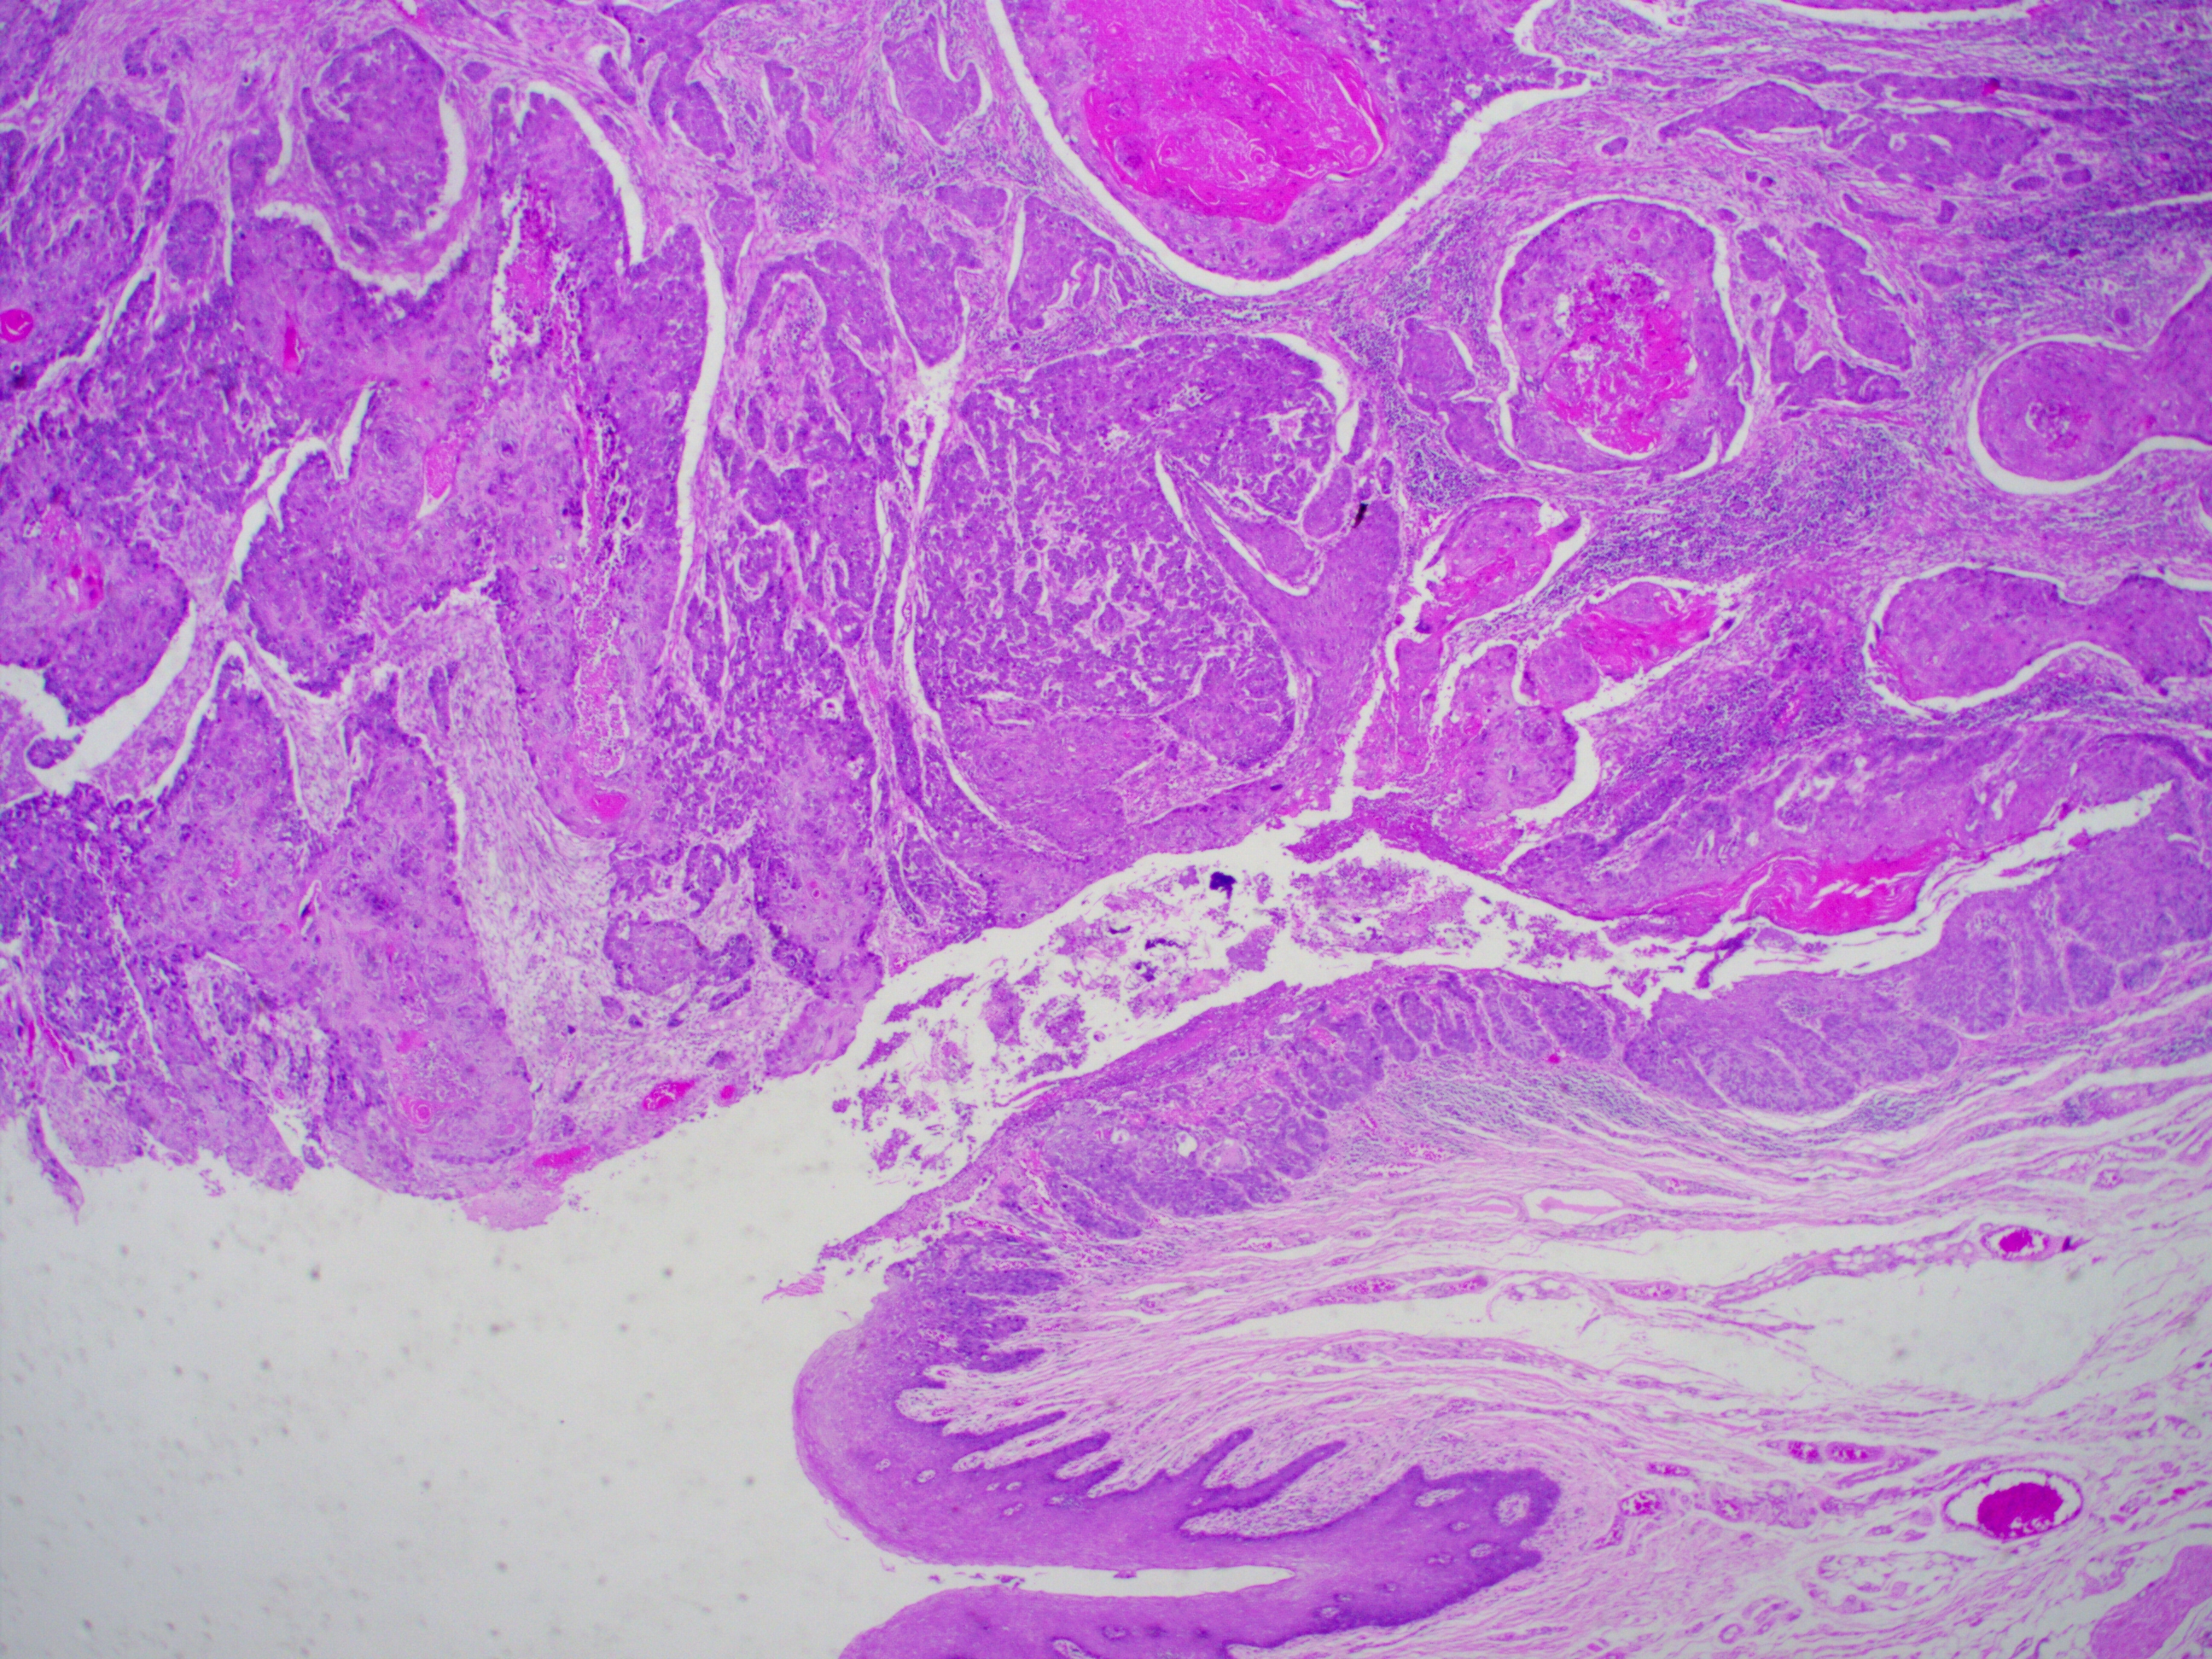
Above: original magnification x20.
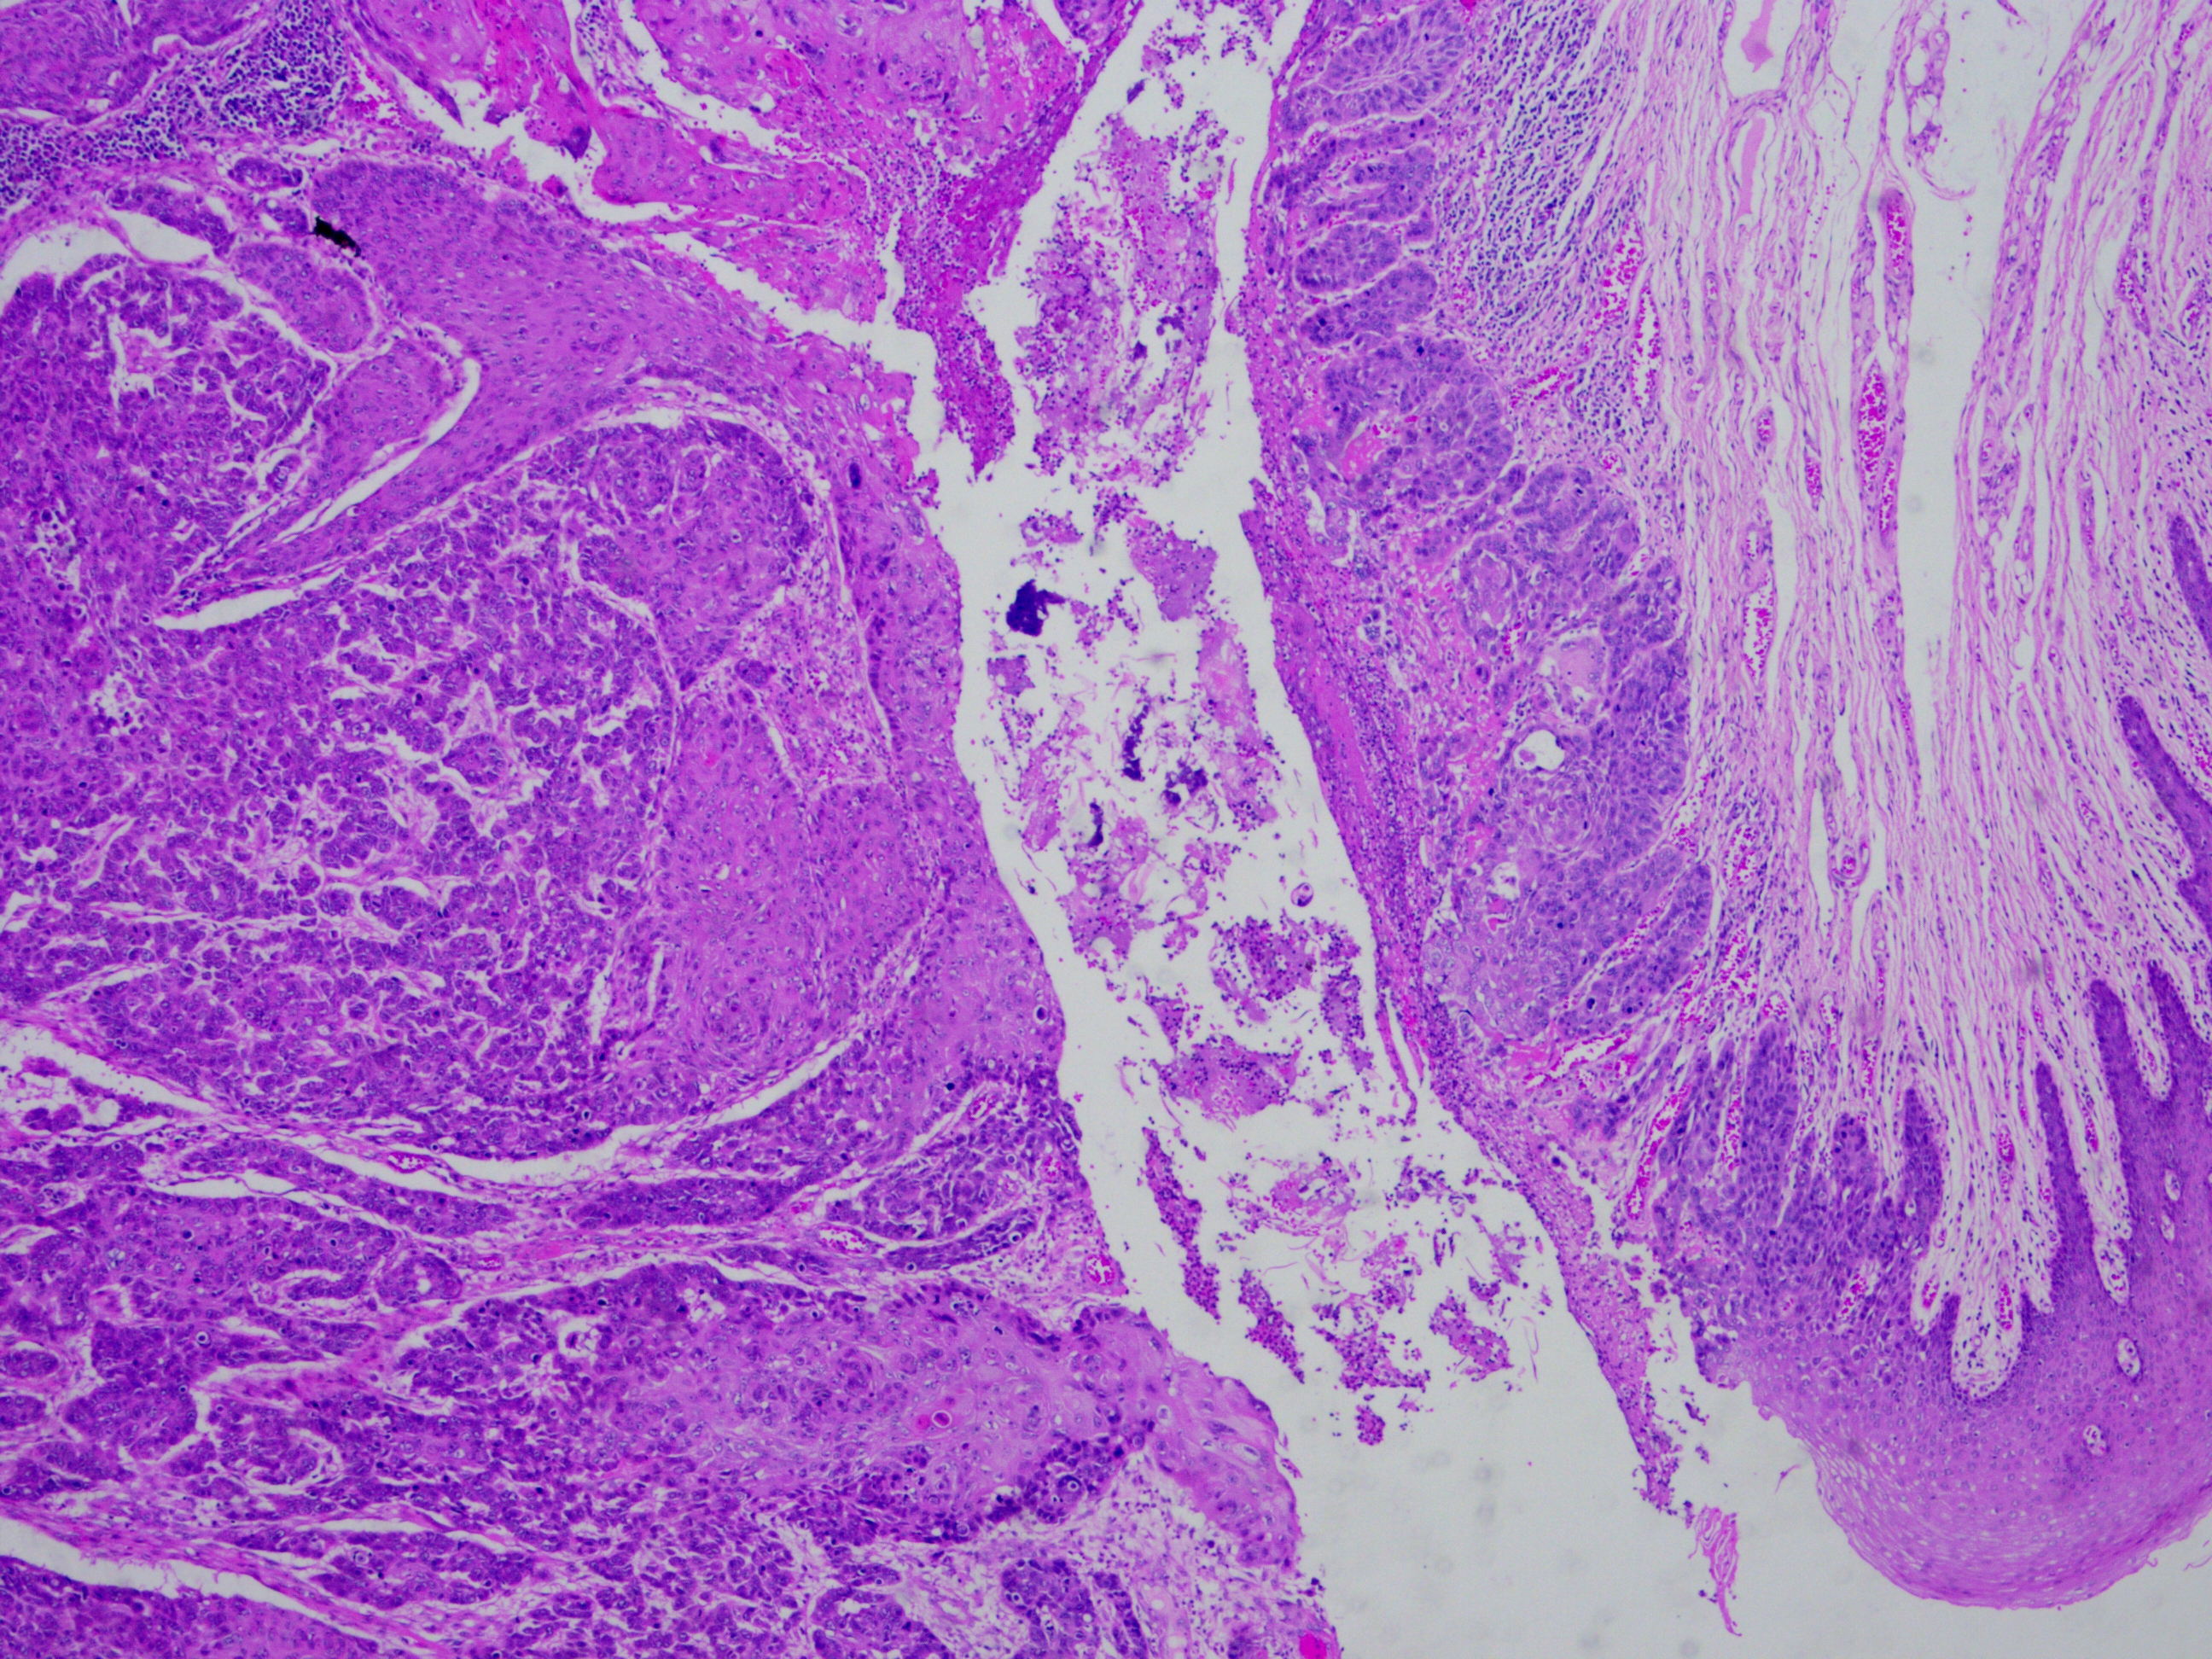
Above: original magnification x40.
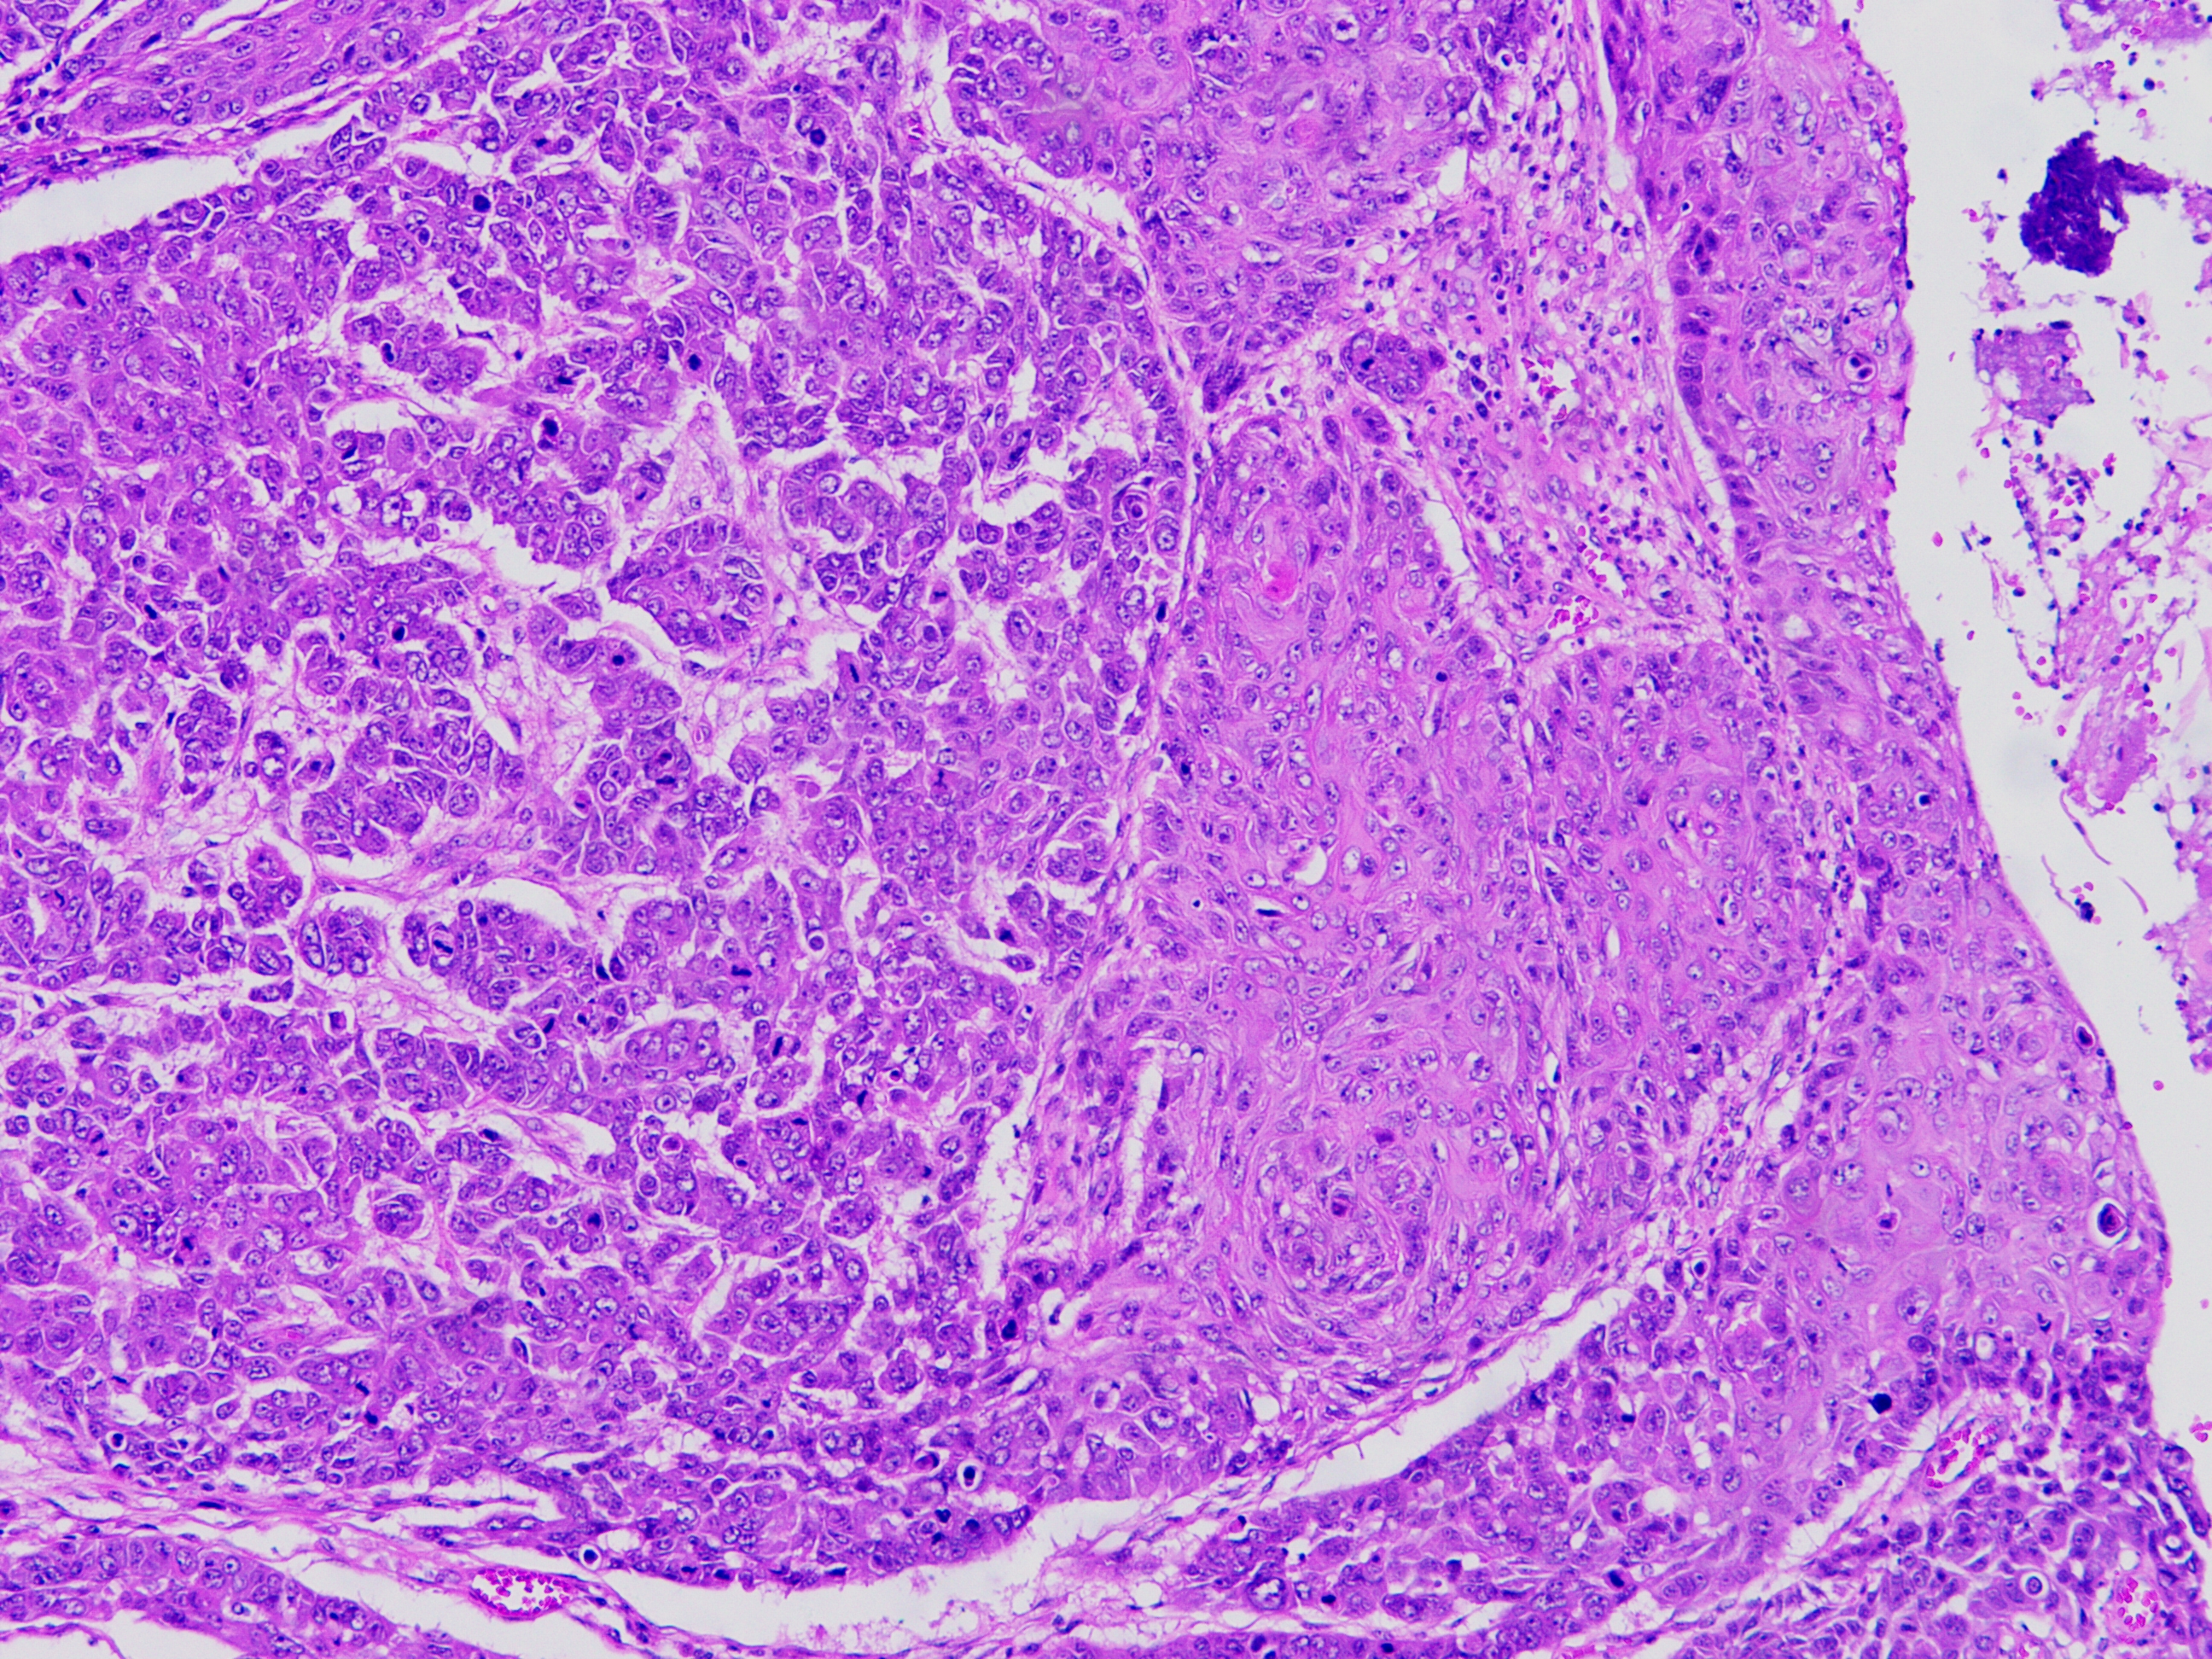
Above: original magnification x100.
H&E-stained tissue from a patient who had surgery for a lesion of the mouth or throat. The photos show the lesion.
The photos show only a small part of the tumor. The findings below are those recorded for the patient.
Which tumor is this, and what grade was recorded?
Squamous cell carcinoma, moderately differentiated.
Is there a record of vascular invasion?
No.
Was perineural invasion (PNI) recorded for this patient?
No.
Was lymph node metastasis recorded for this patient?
No, none was recorded.
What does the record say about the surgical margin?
Clear of tumor.